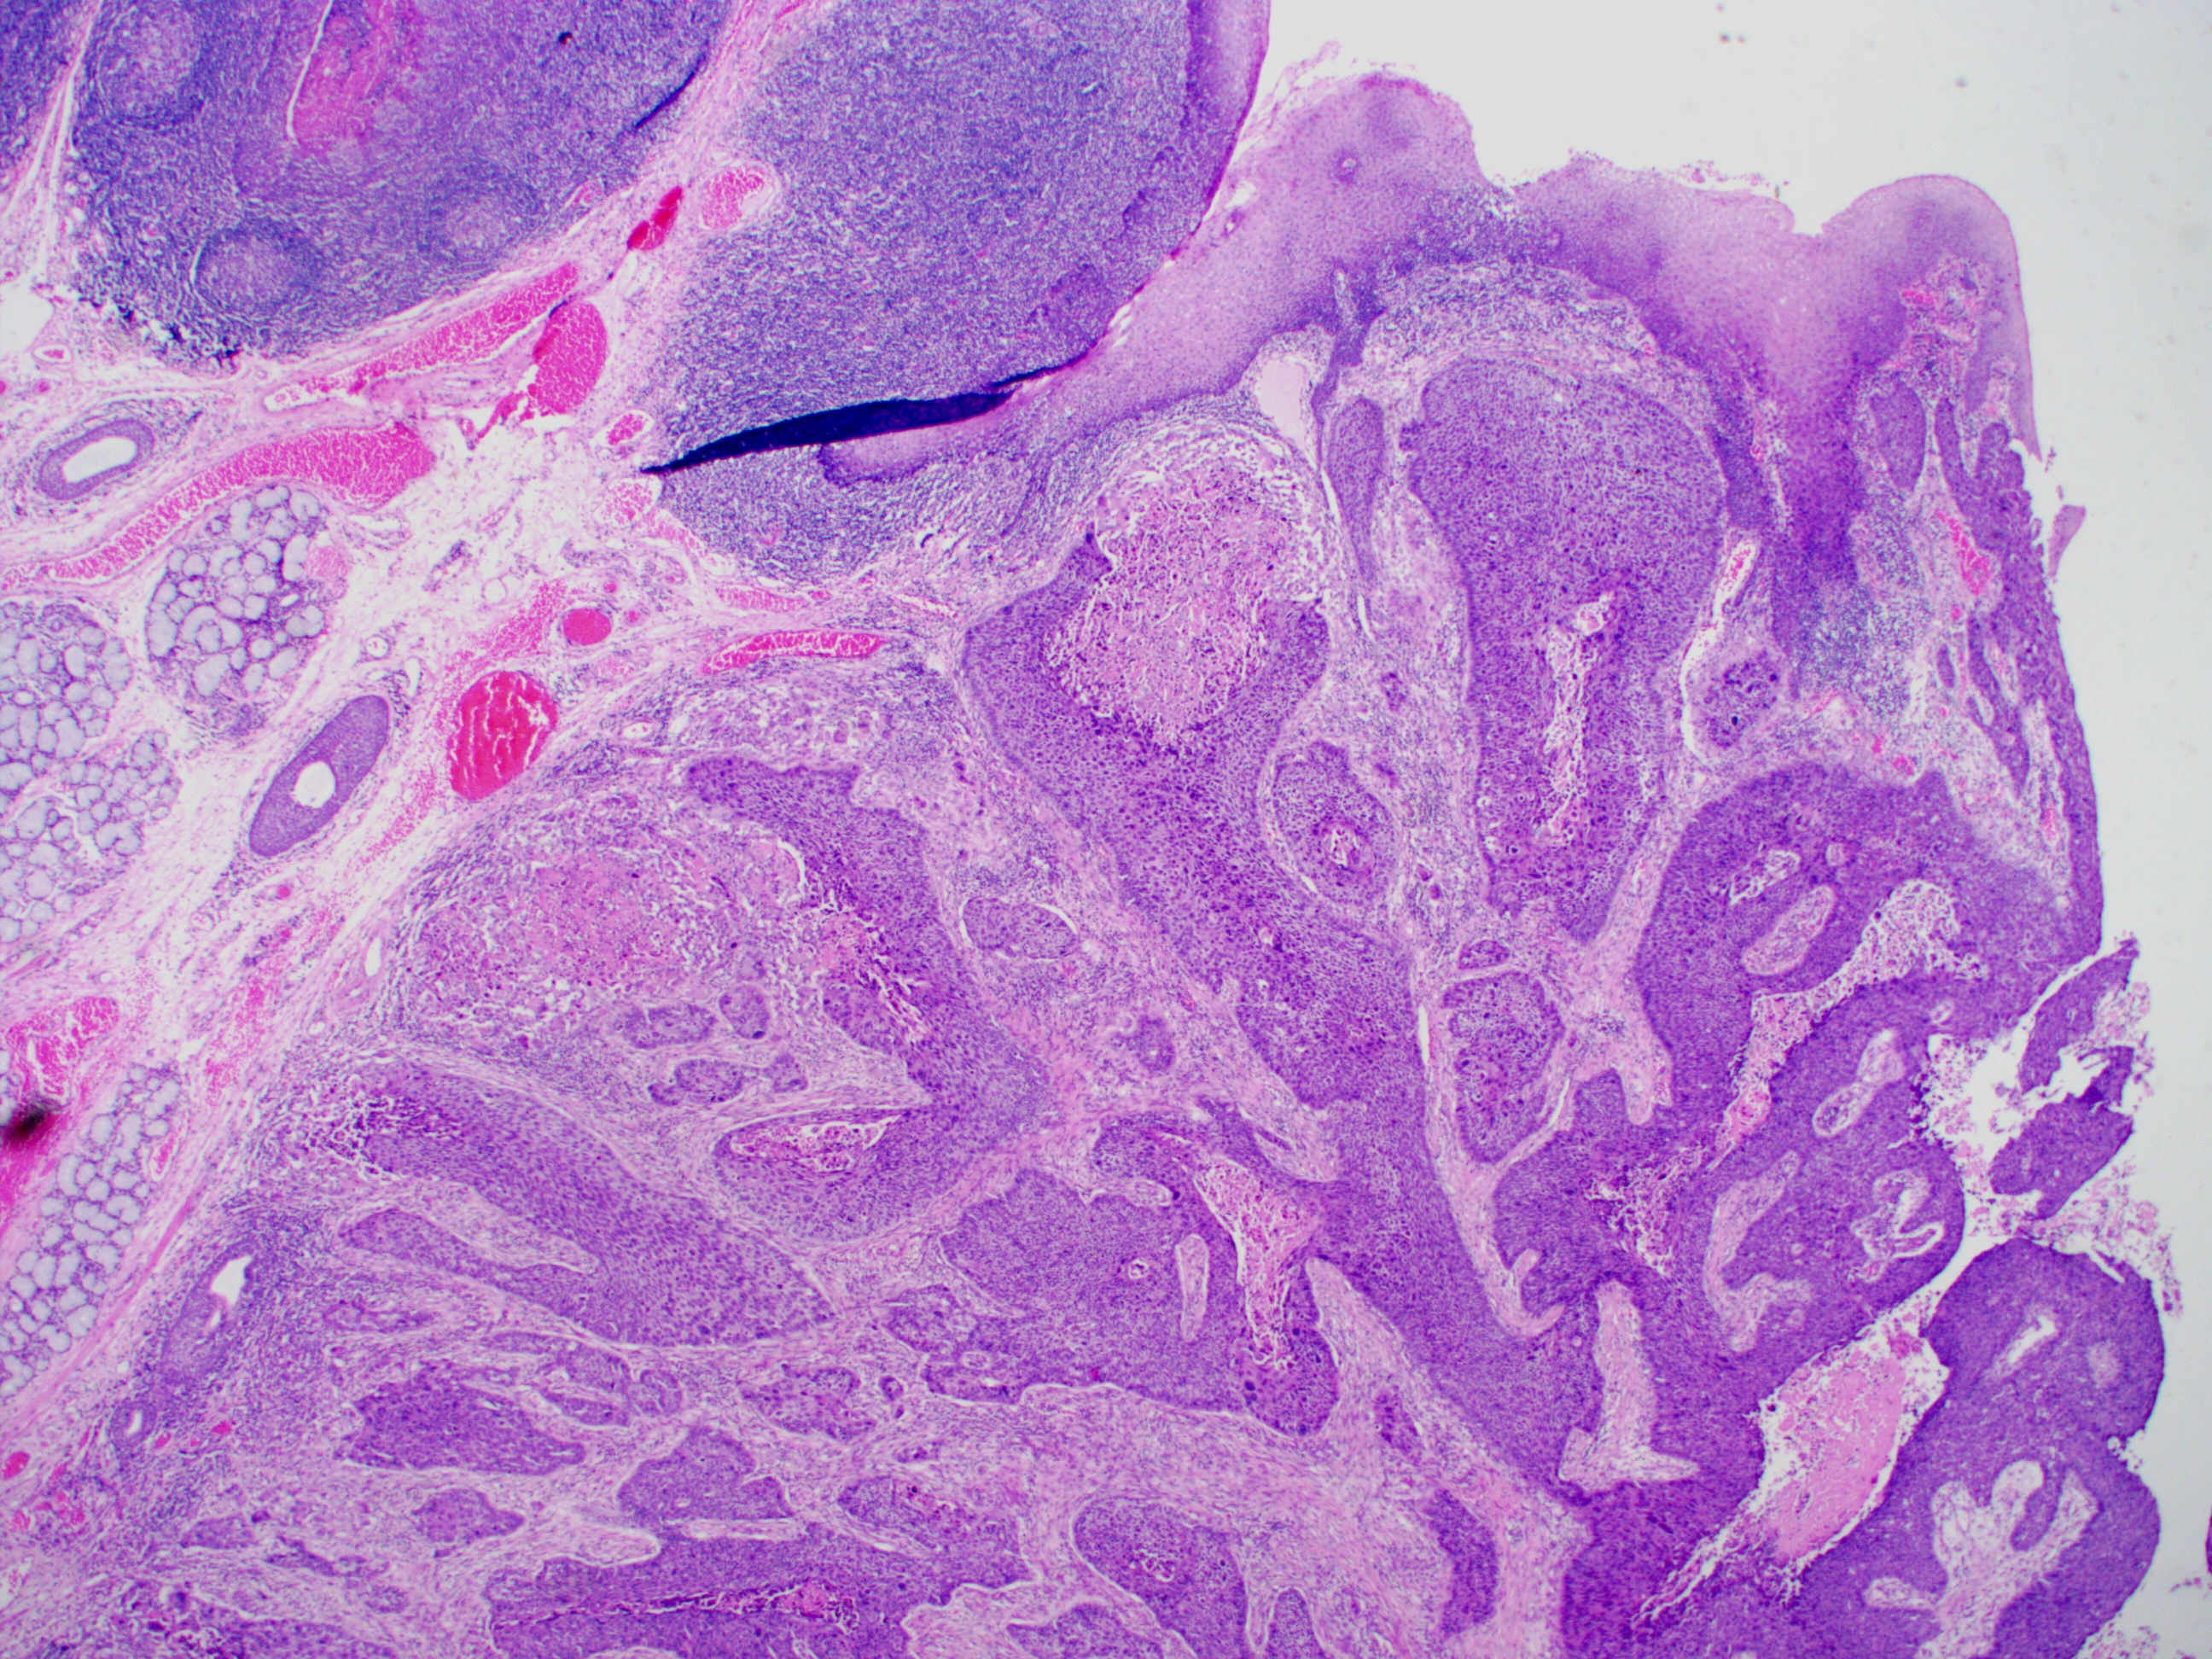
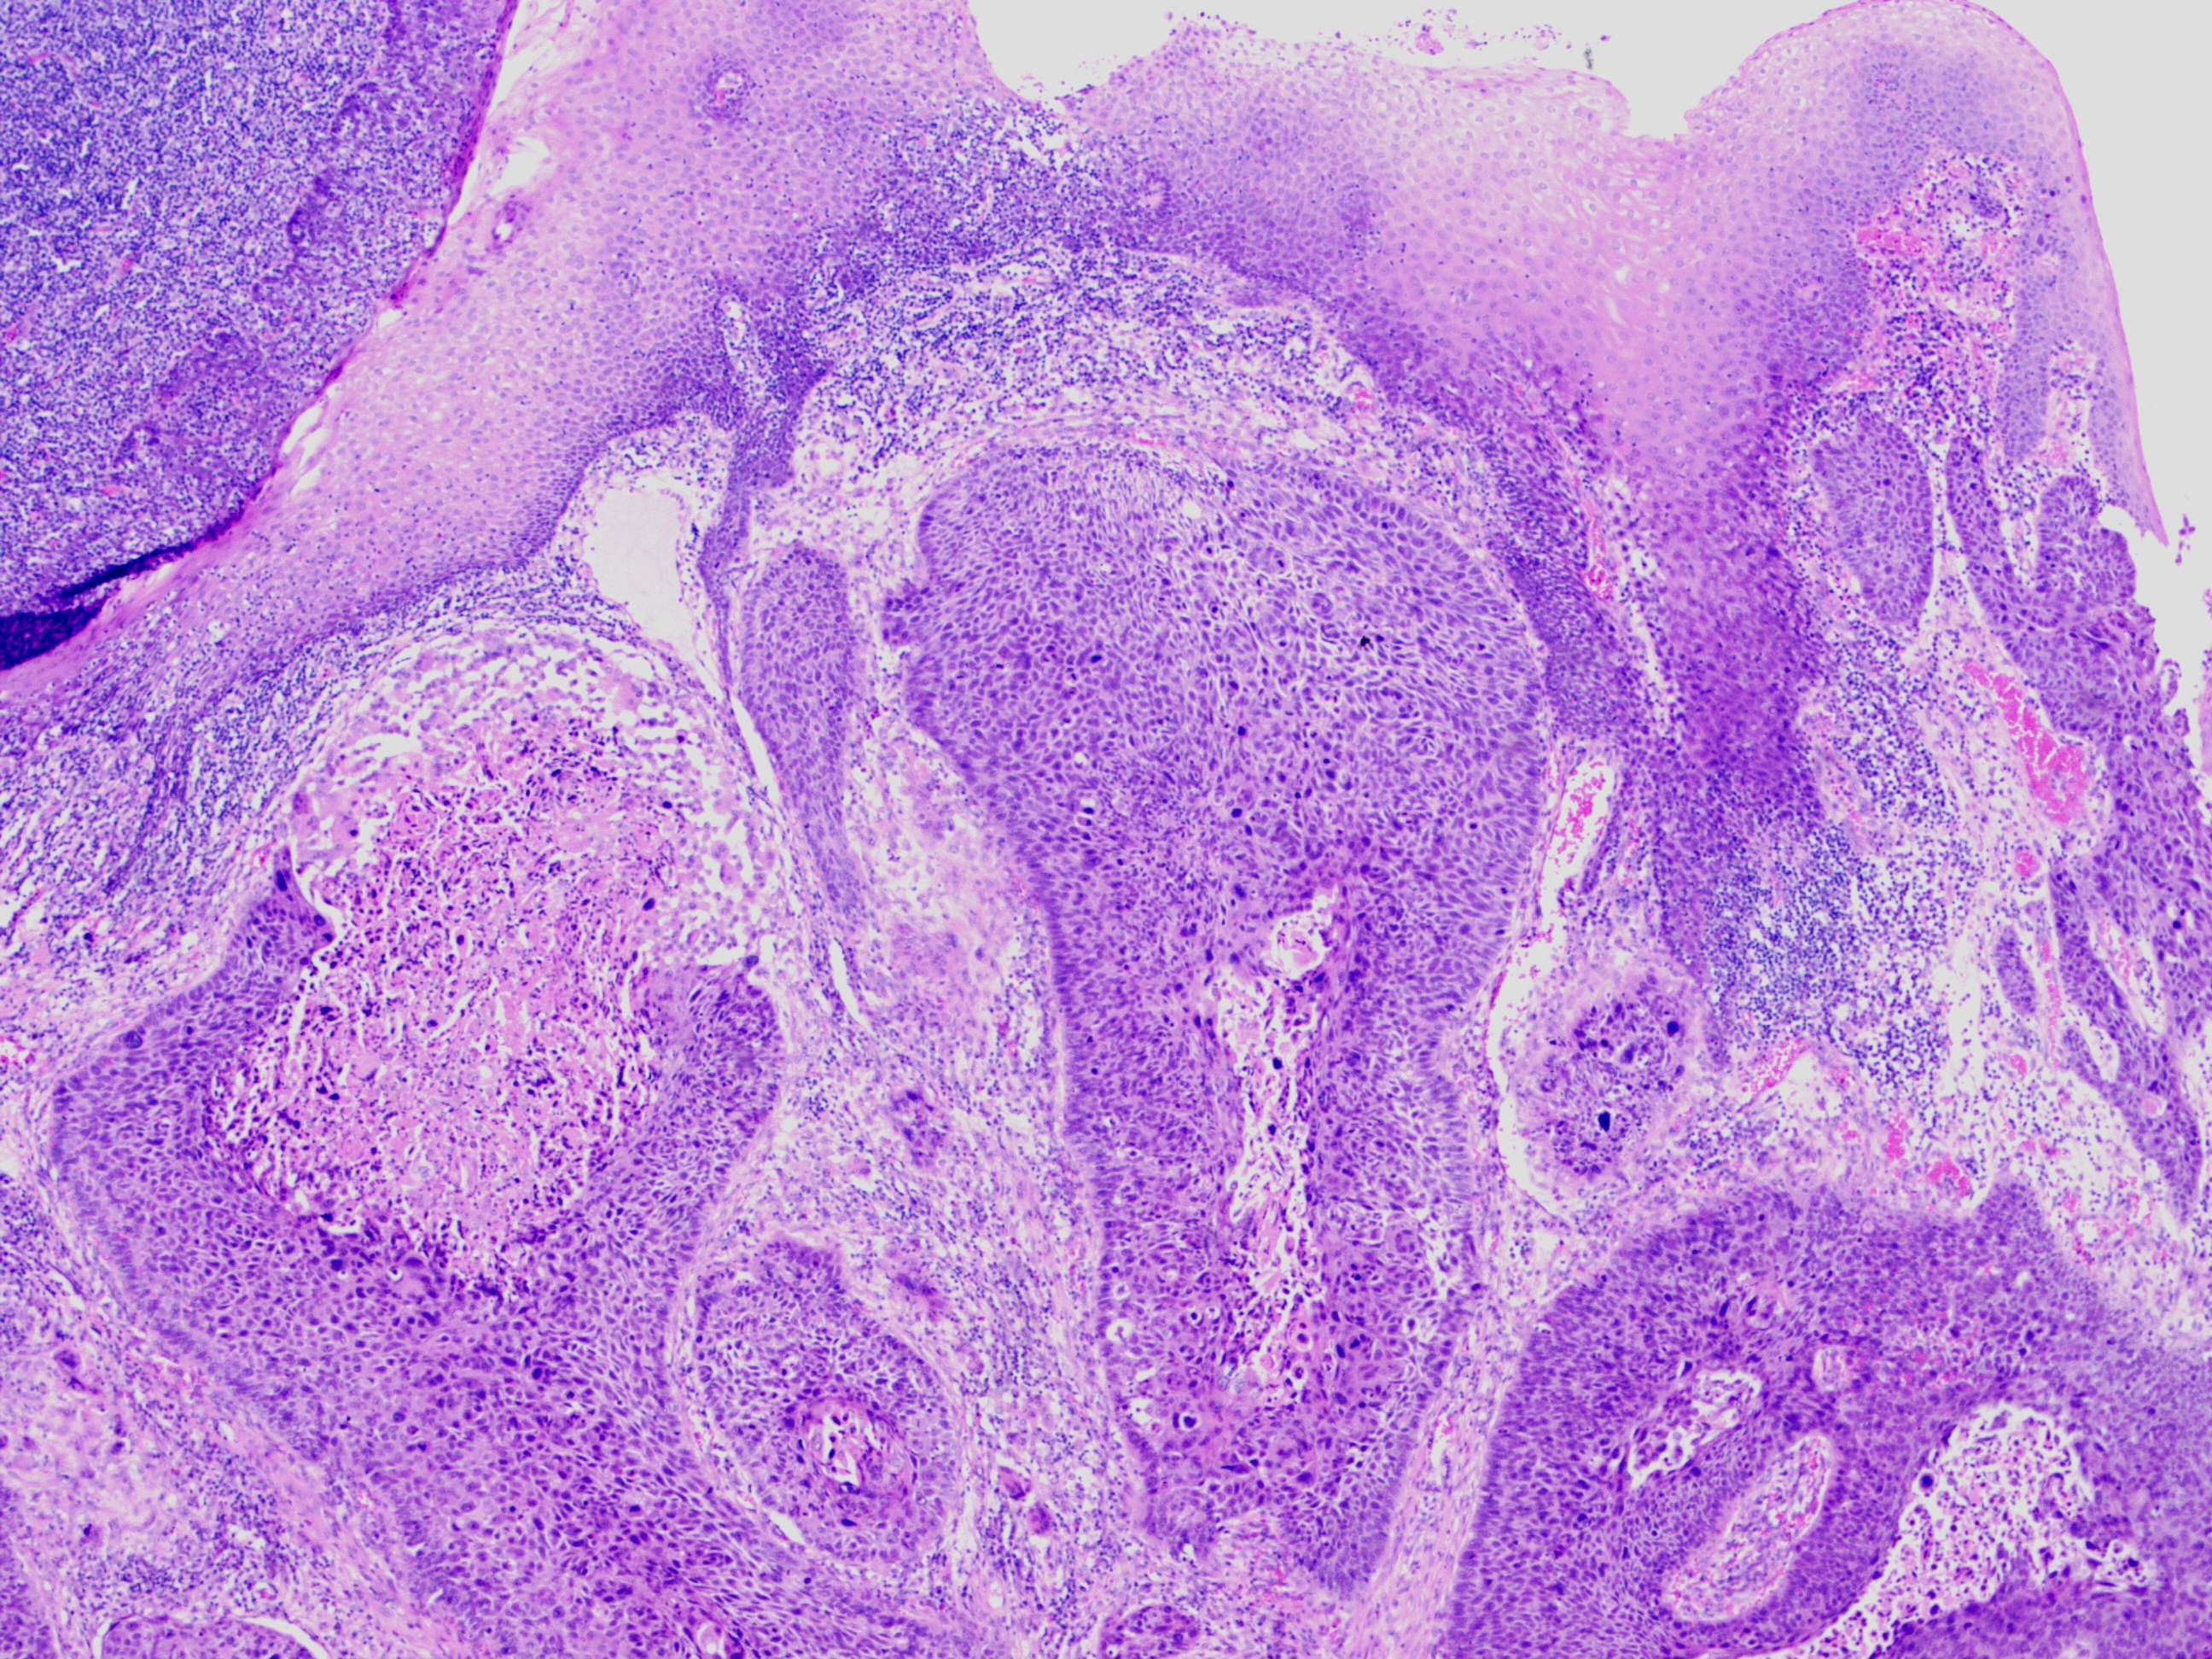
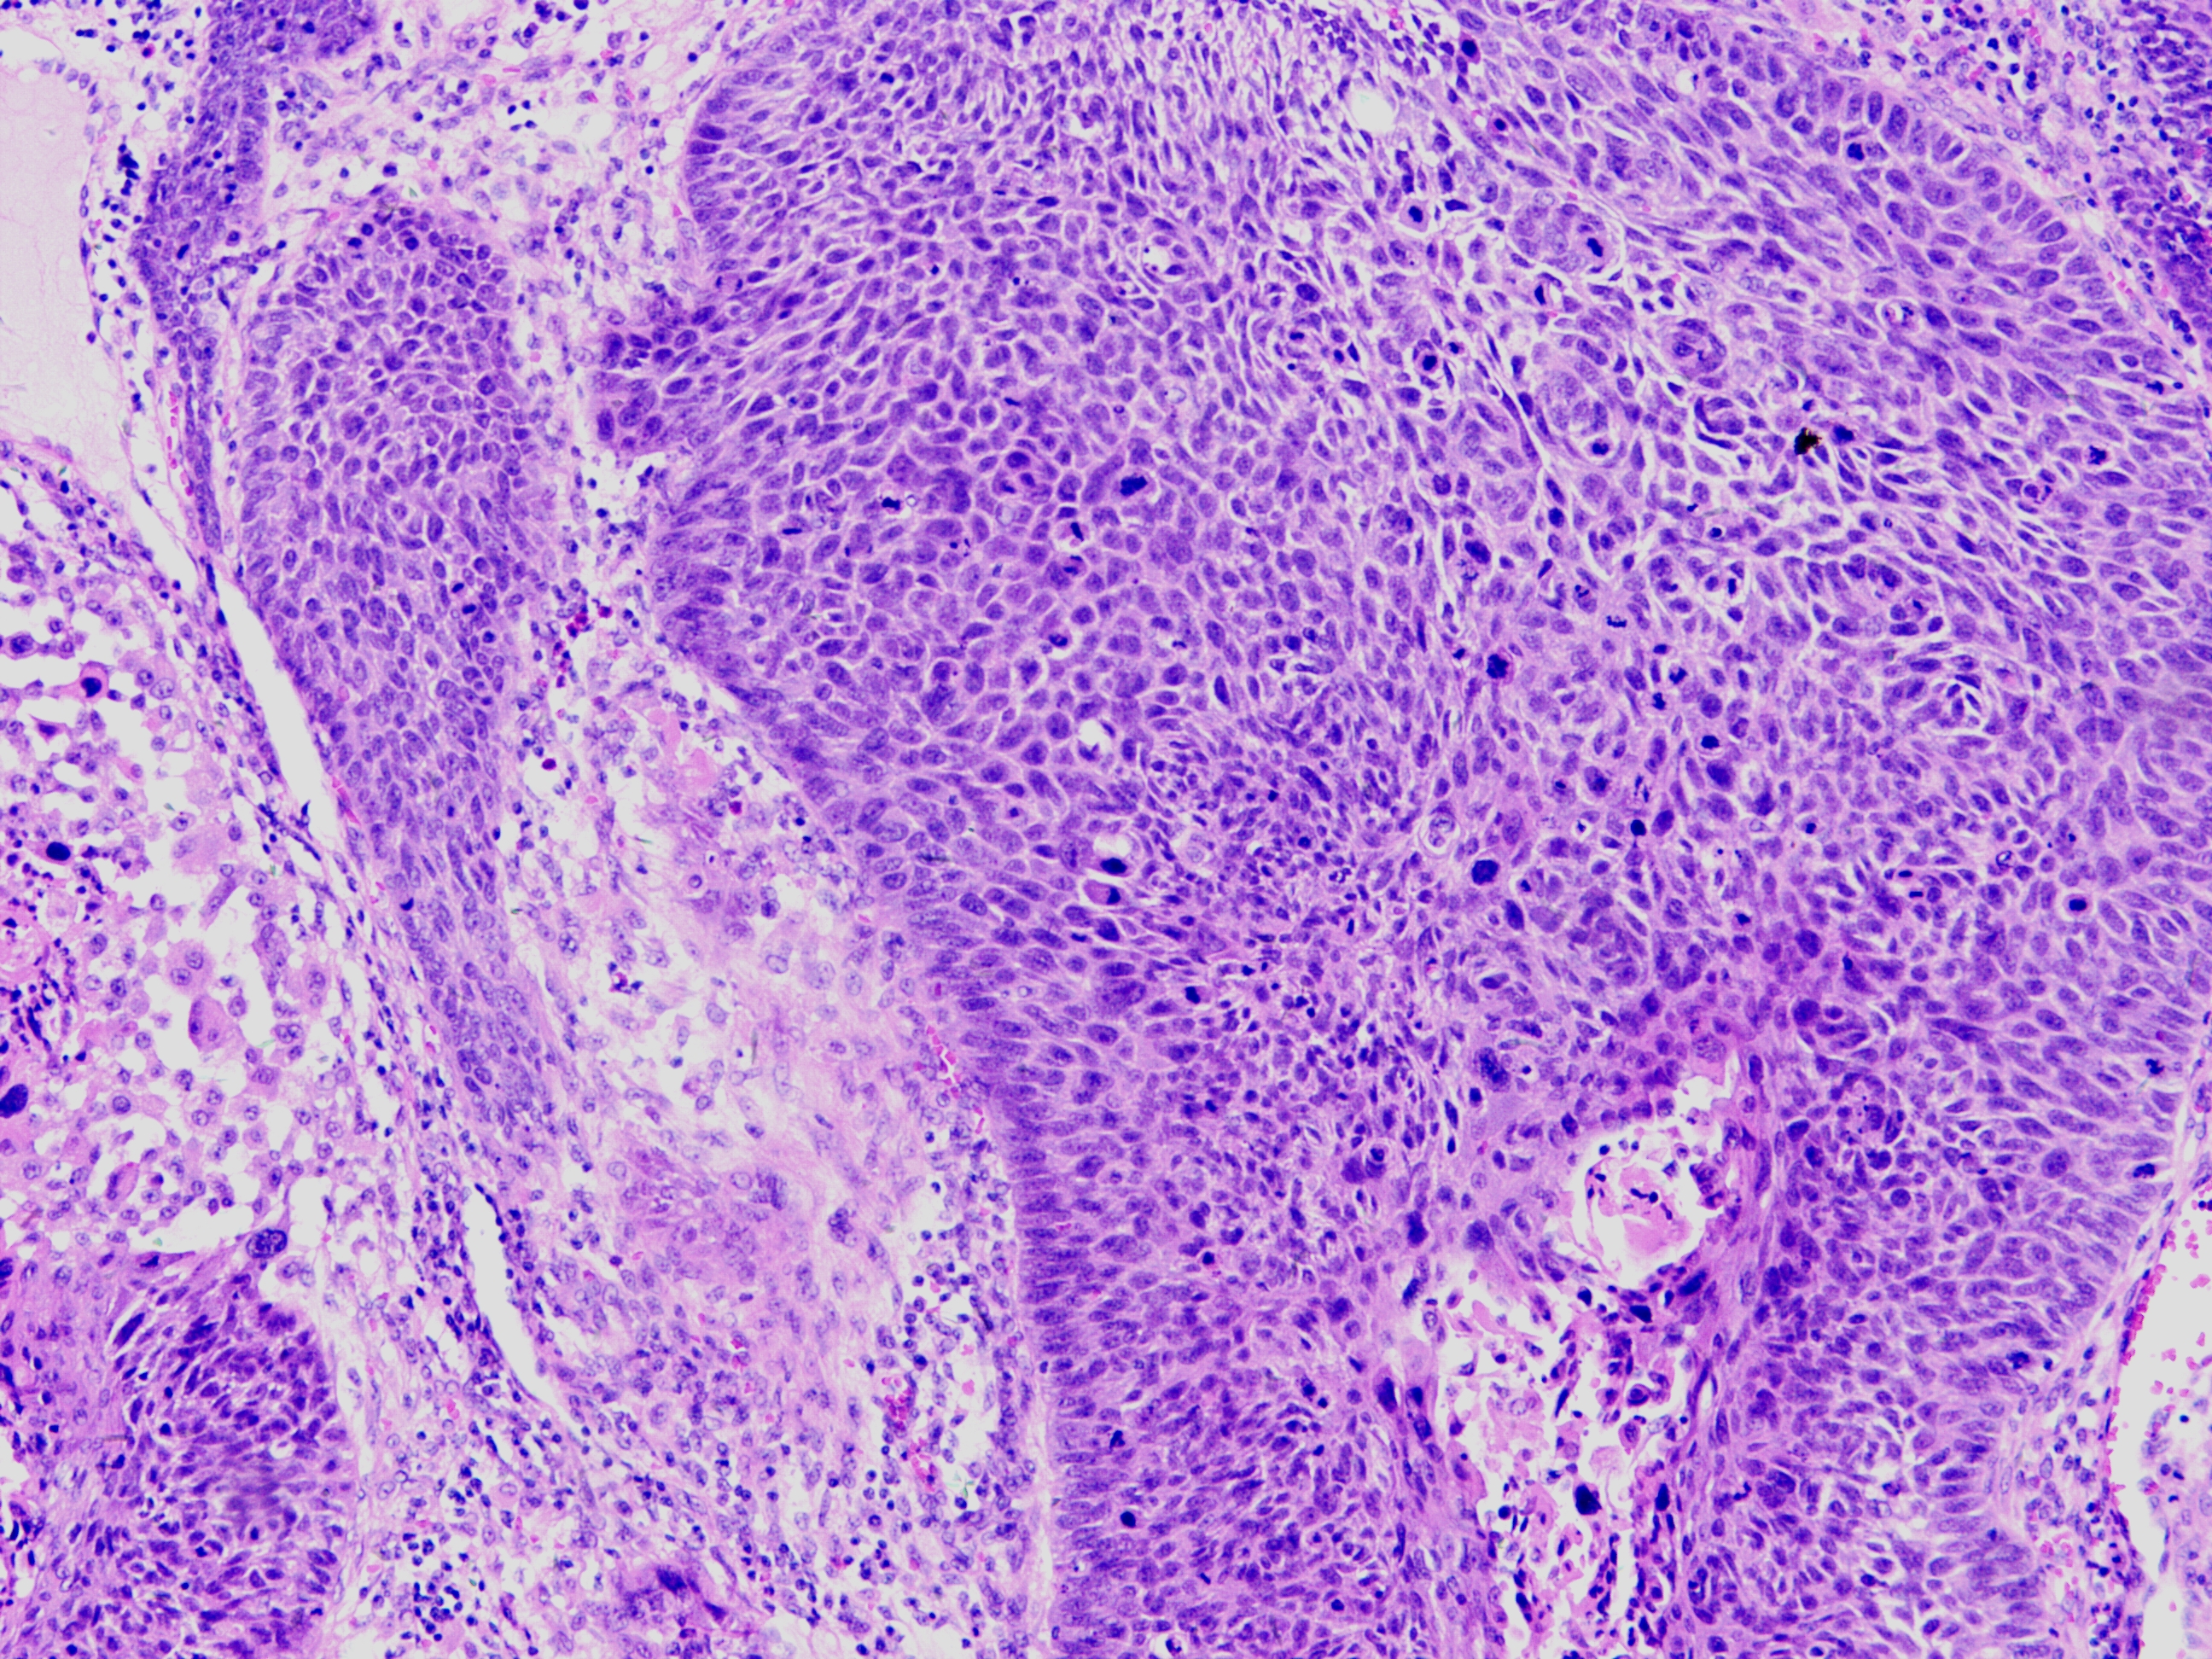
Hematoxylin and eosin section from the oropharynx or palate, with the tumor photographed through the microscope using 2x, 4x and 10x objectives, in that order.
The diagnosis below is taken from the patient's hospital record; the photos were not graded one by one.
The tumor was diagnosed as poorly differentiated squamous cell carcinoma of the oropharynx or palate.